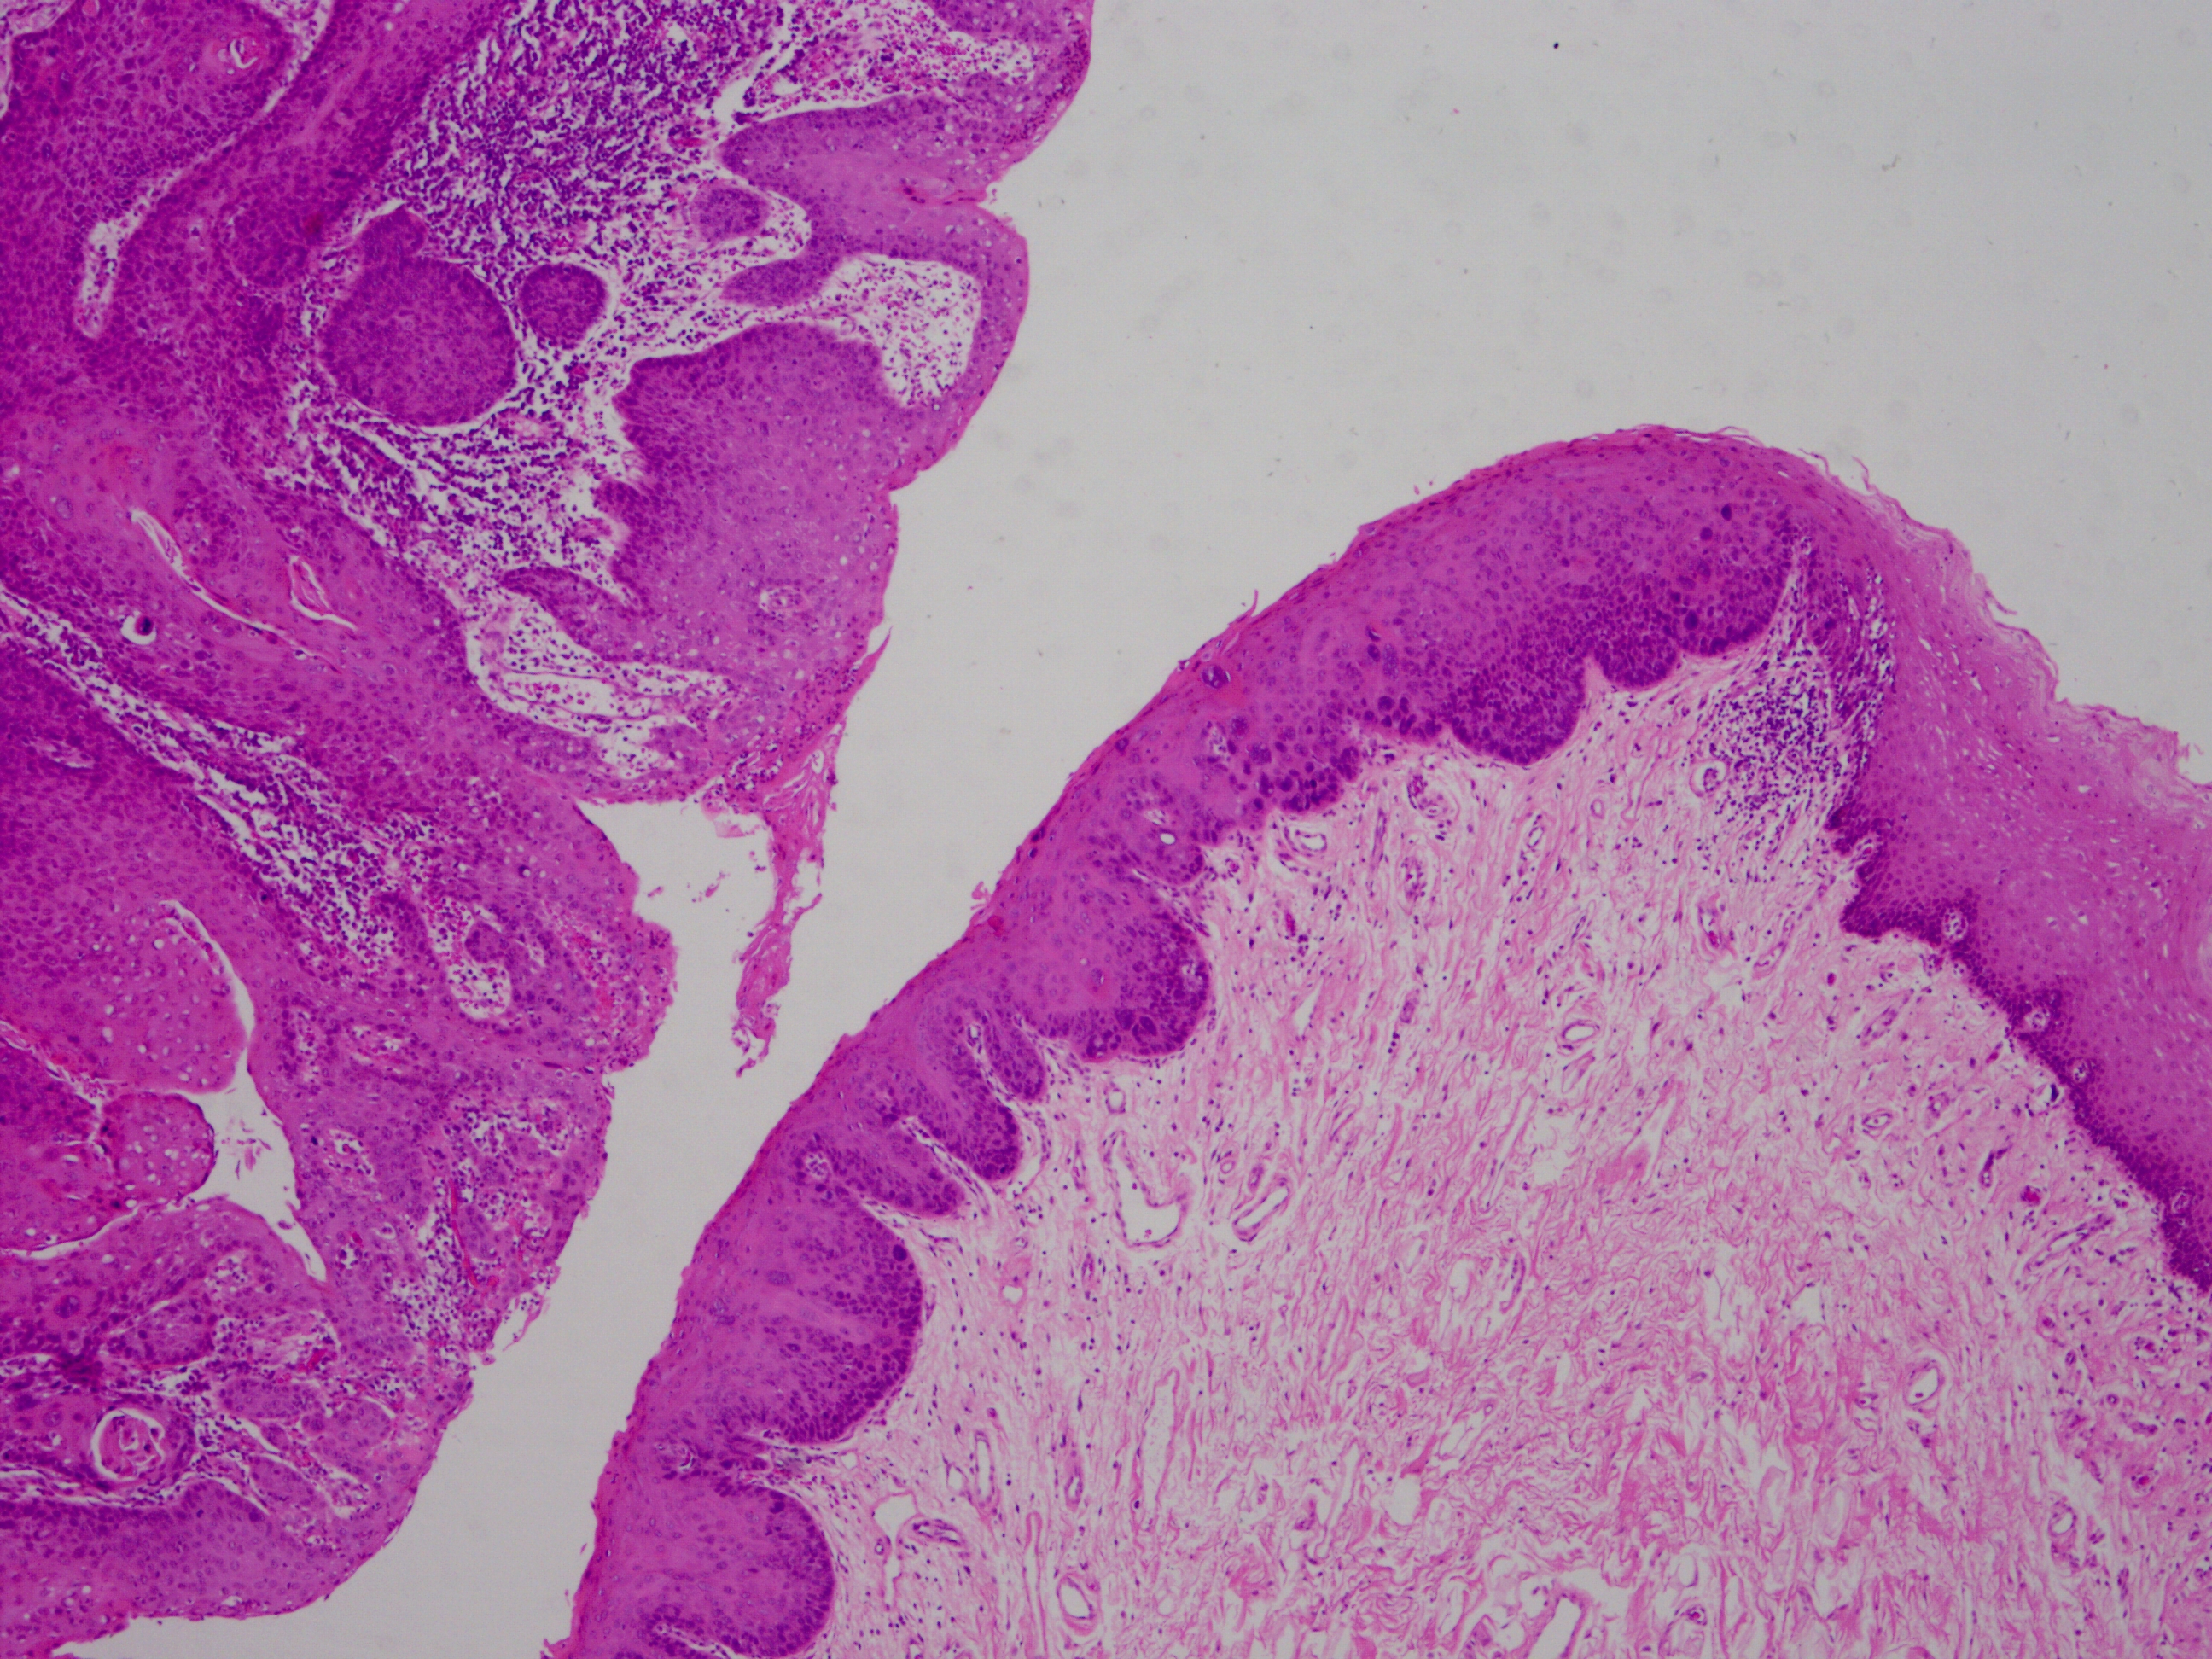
Image 1: H&E stain, original magnification x40.
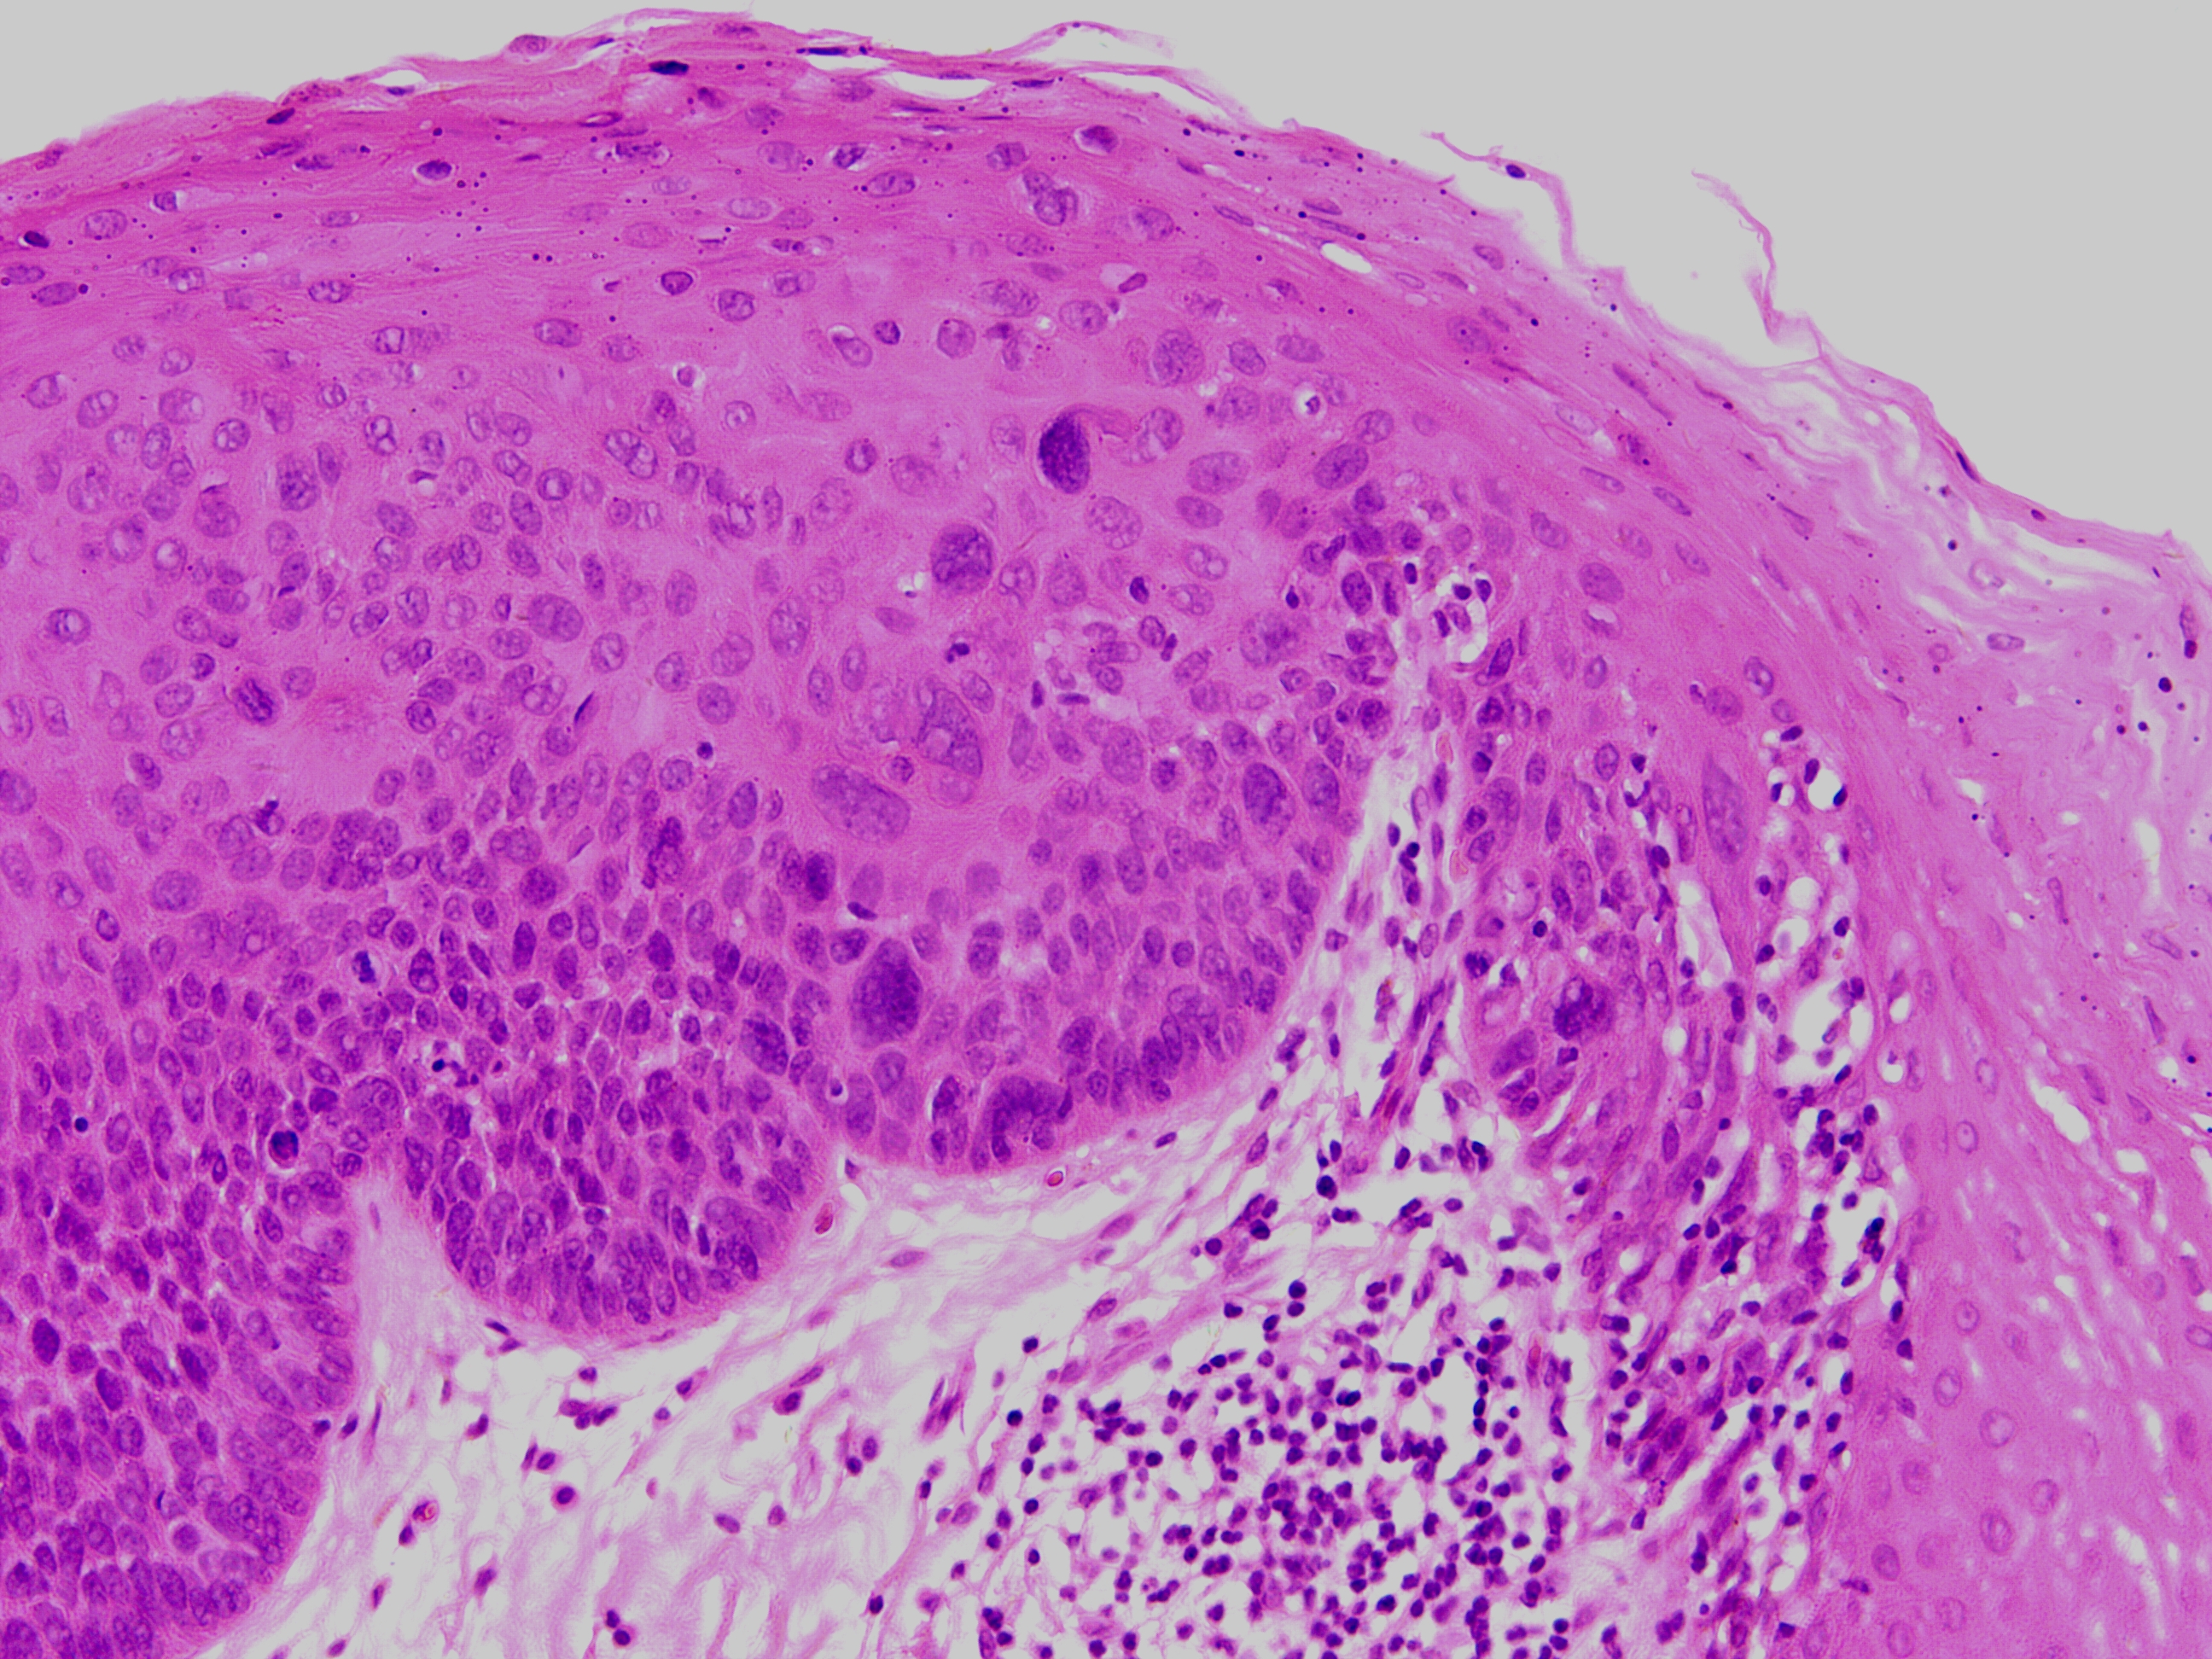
Image 2: H&E stain, original magnification x200.
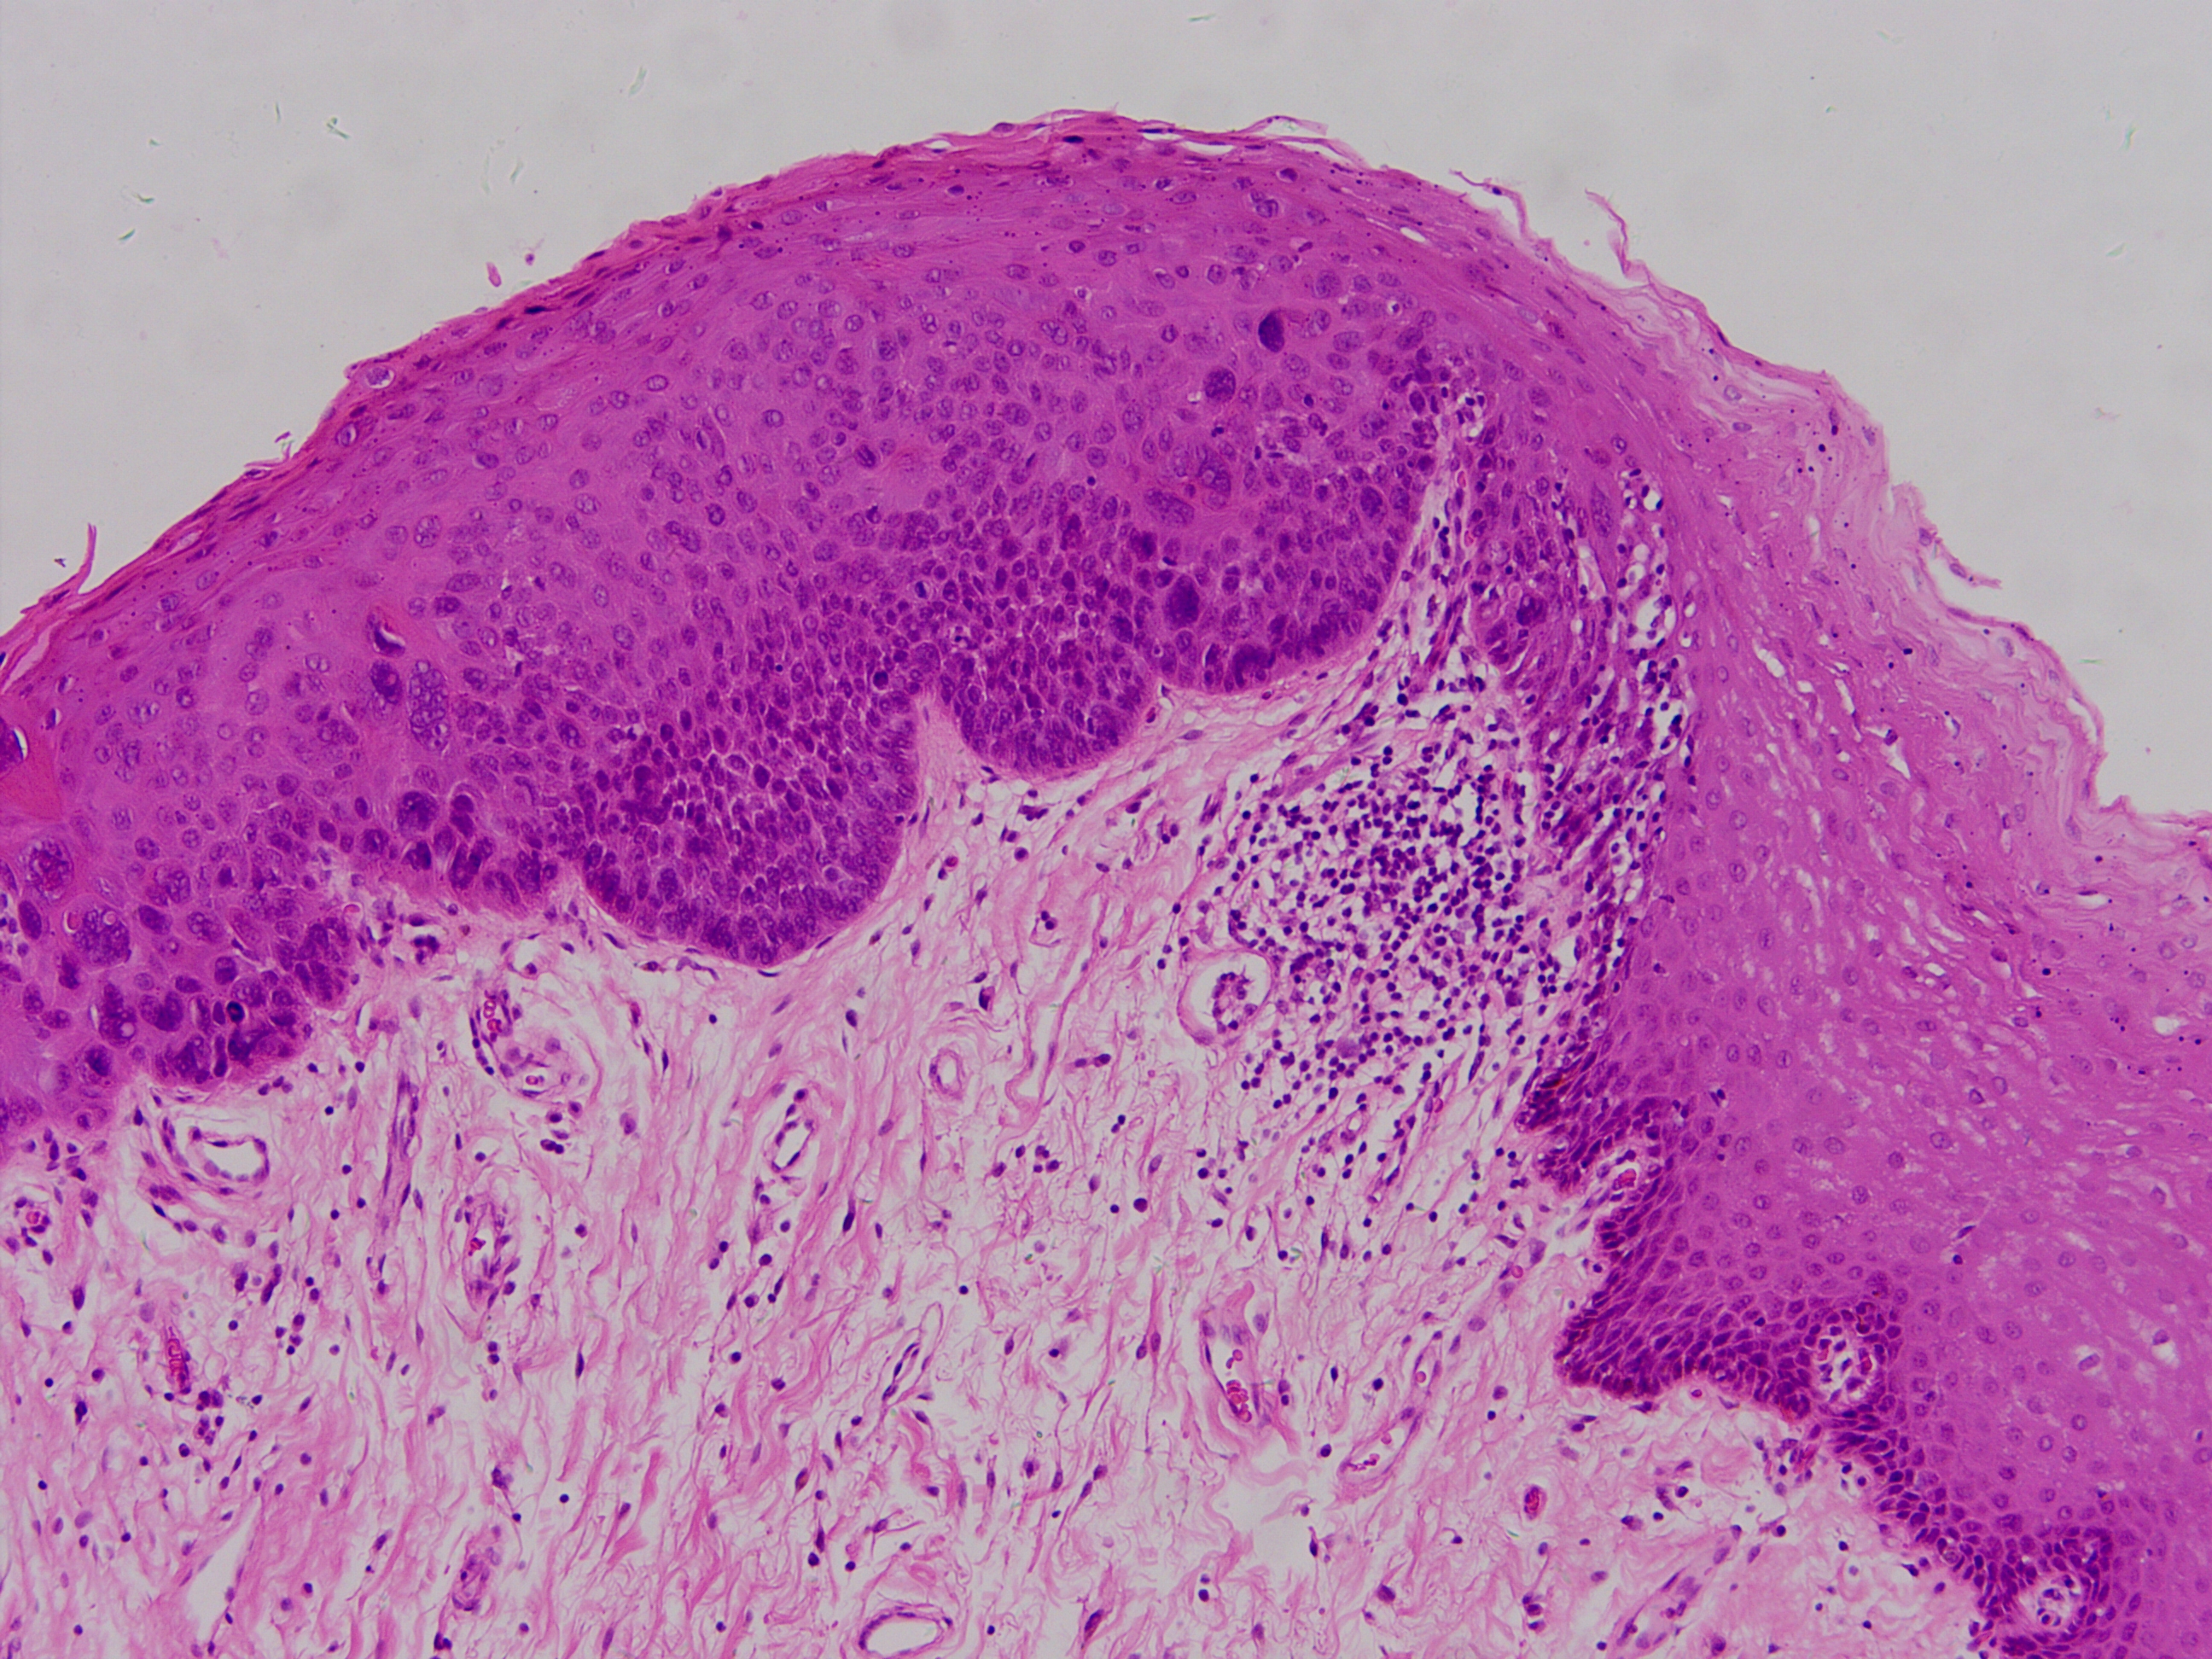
Image 3: H&E stain, original magnification x100.
Hematoxylin and eosin section from the tongue, with the lesion photographed through the microscope.
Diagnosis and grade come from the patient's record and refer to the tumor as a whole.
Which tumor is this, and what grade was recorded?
Moderately differentiated squamous cell carcinoma of the tongue.